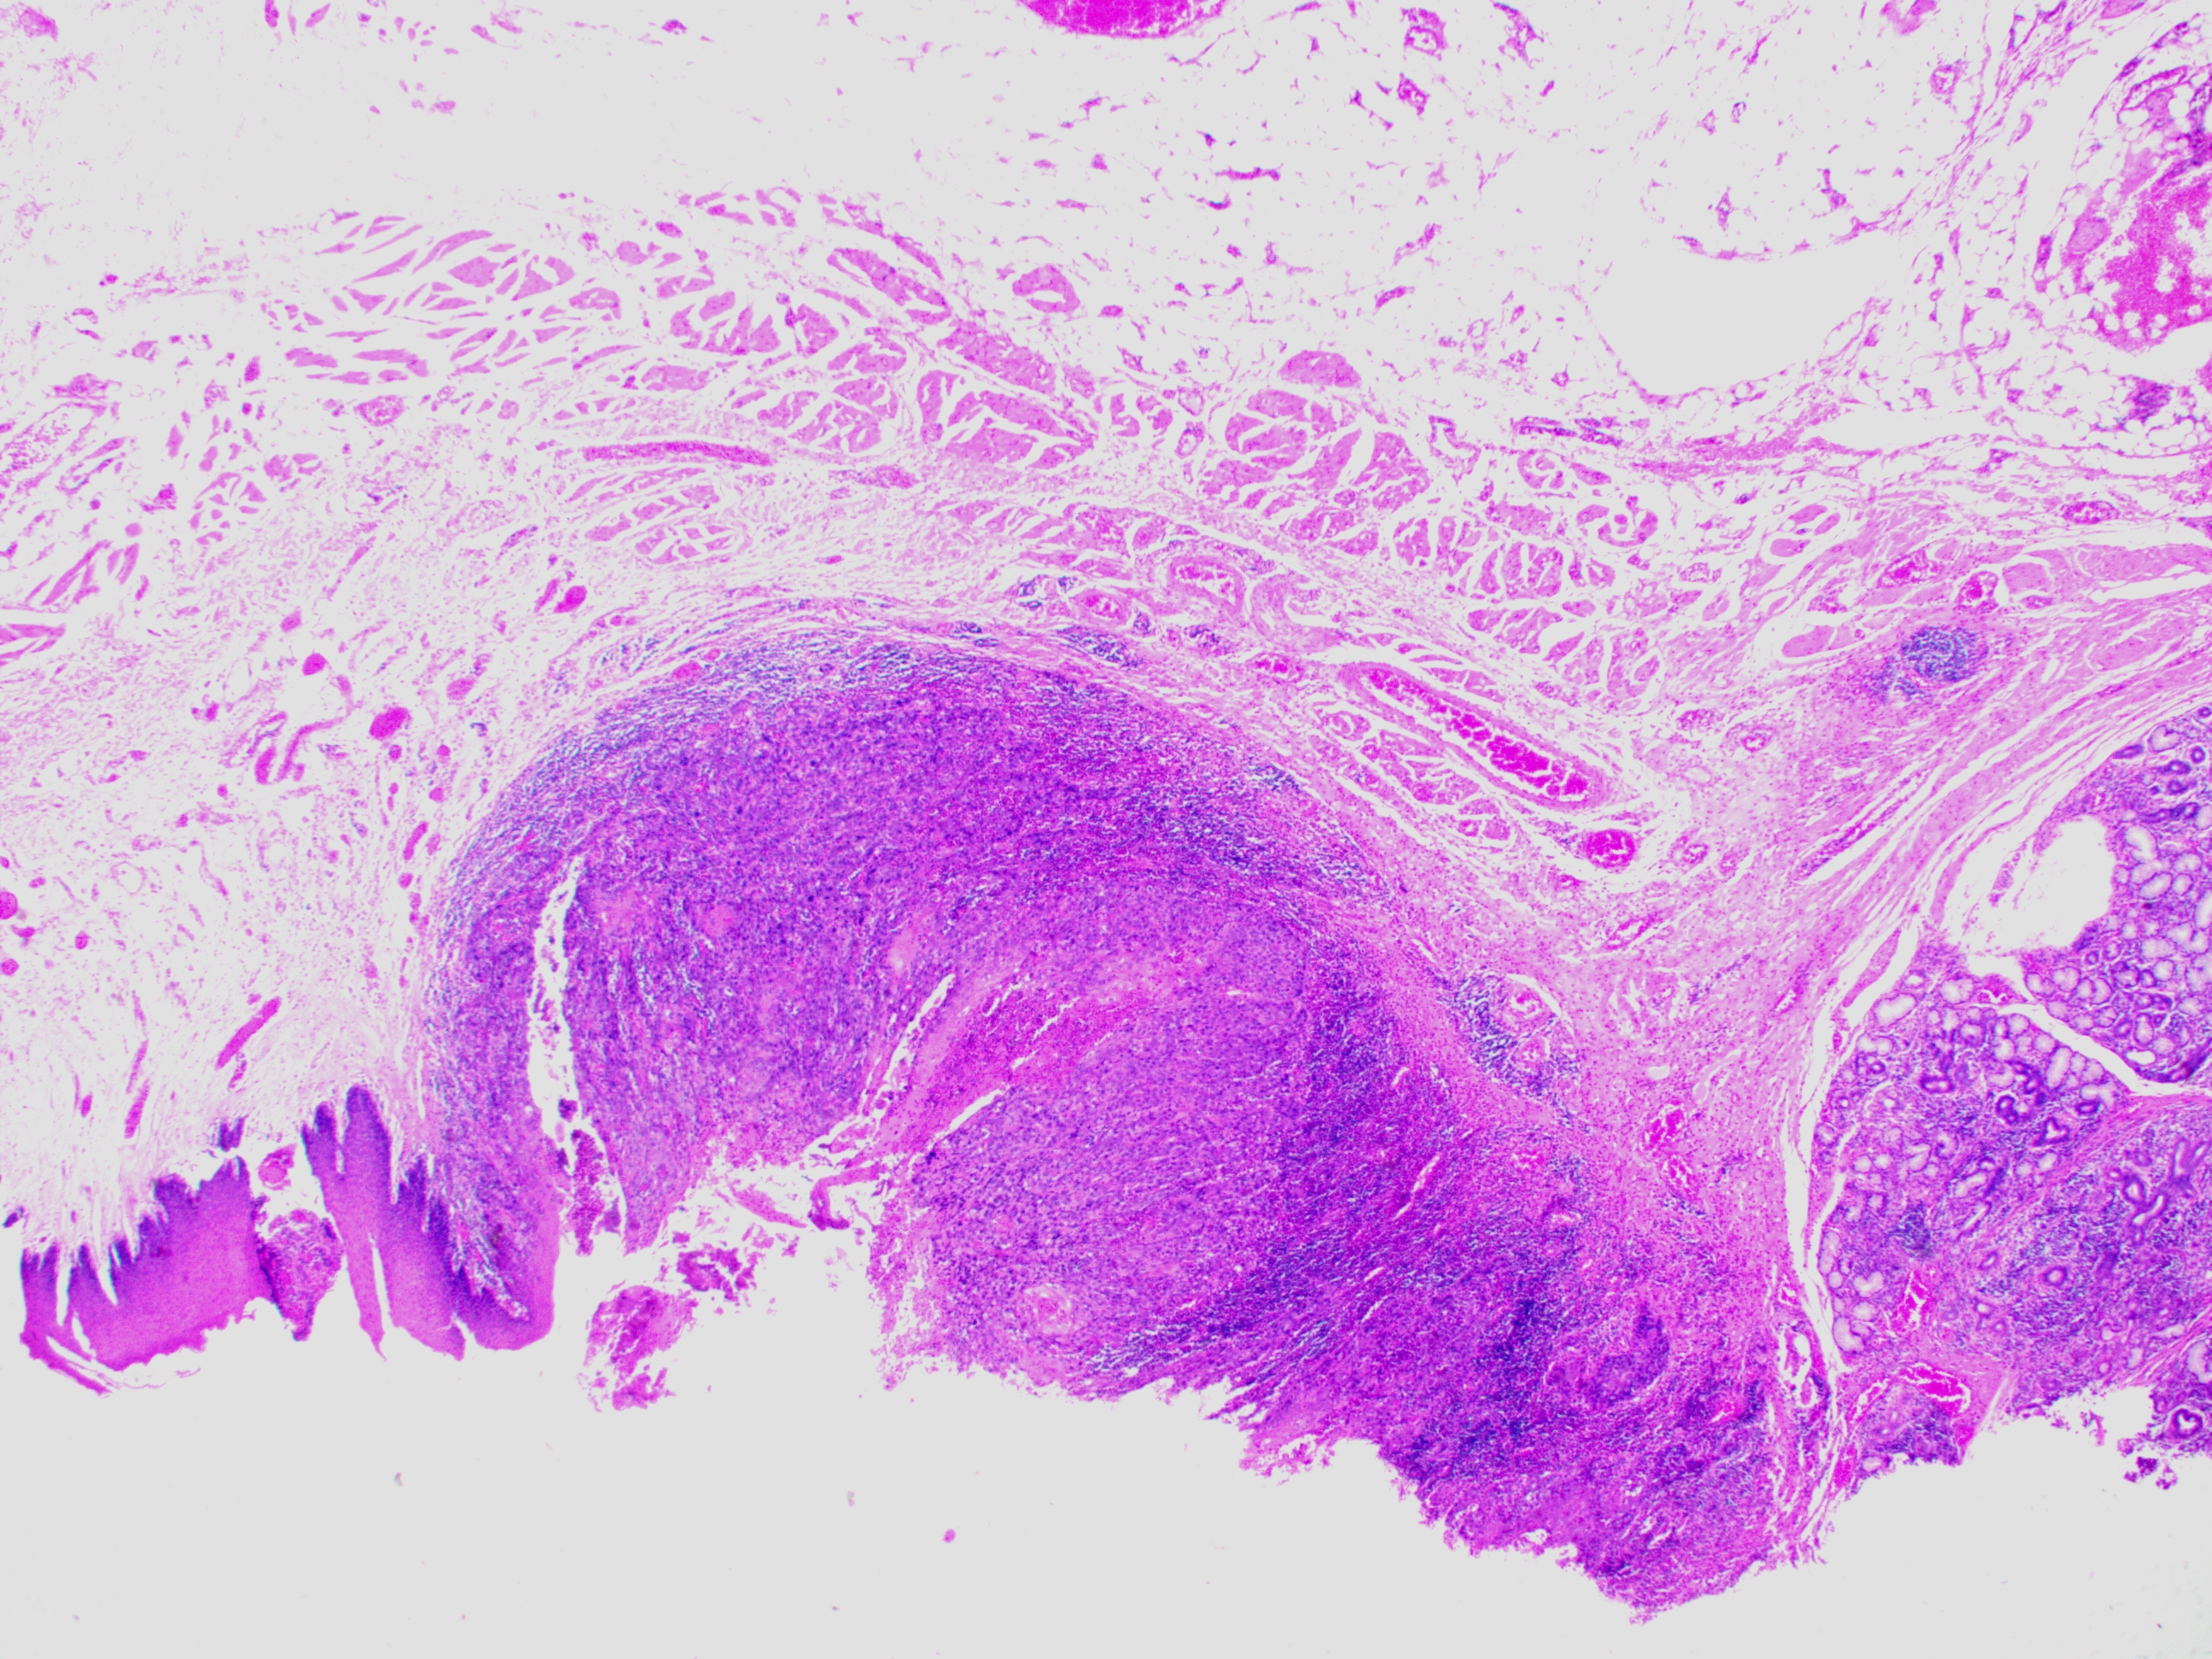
View 1: 2× objective.
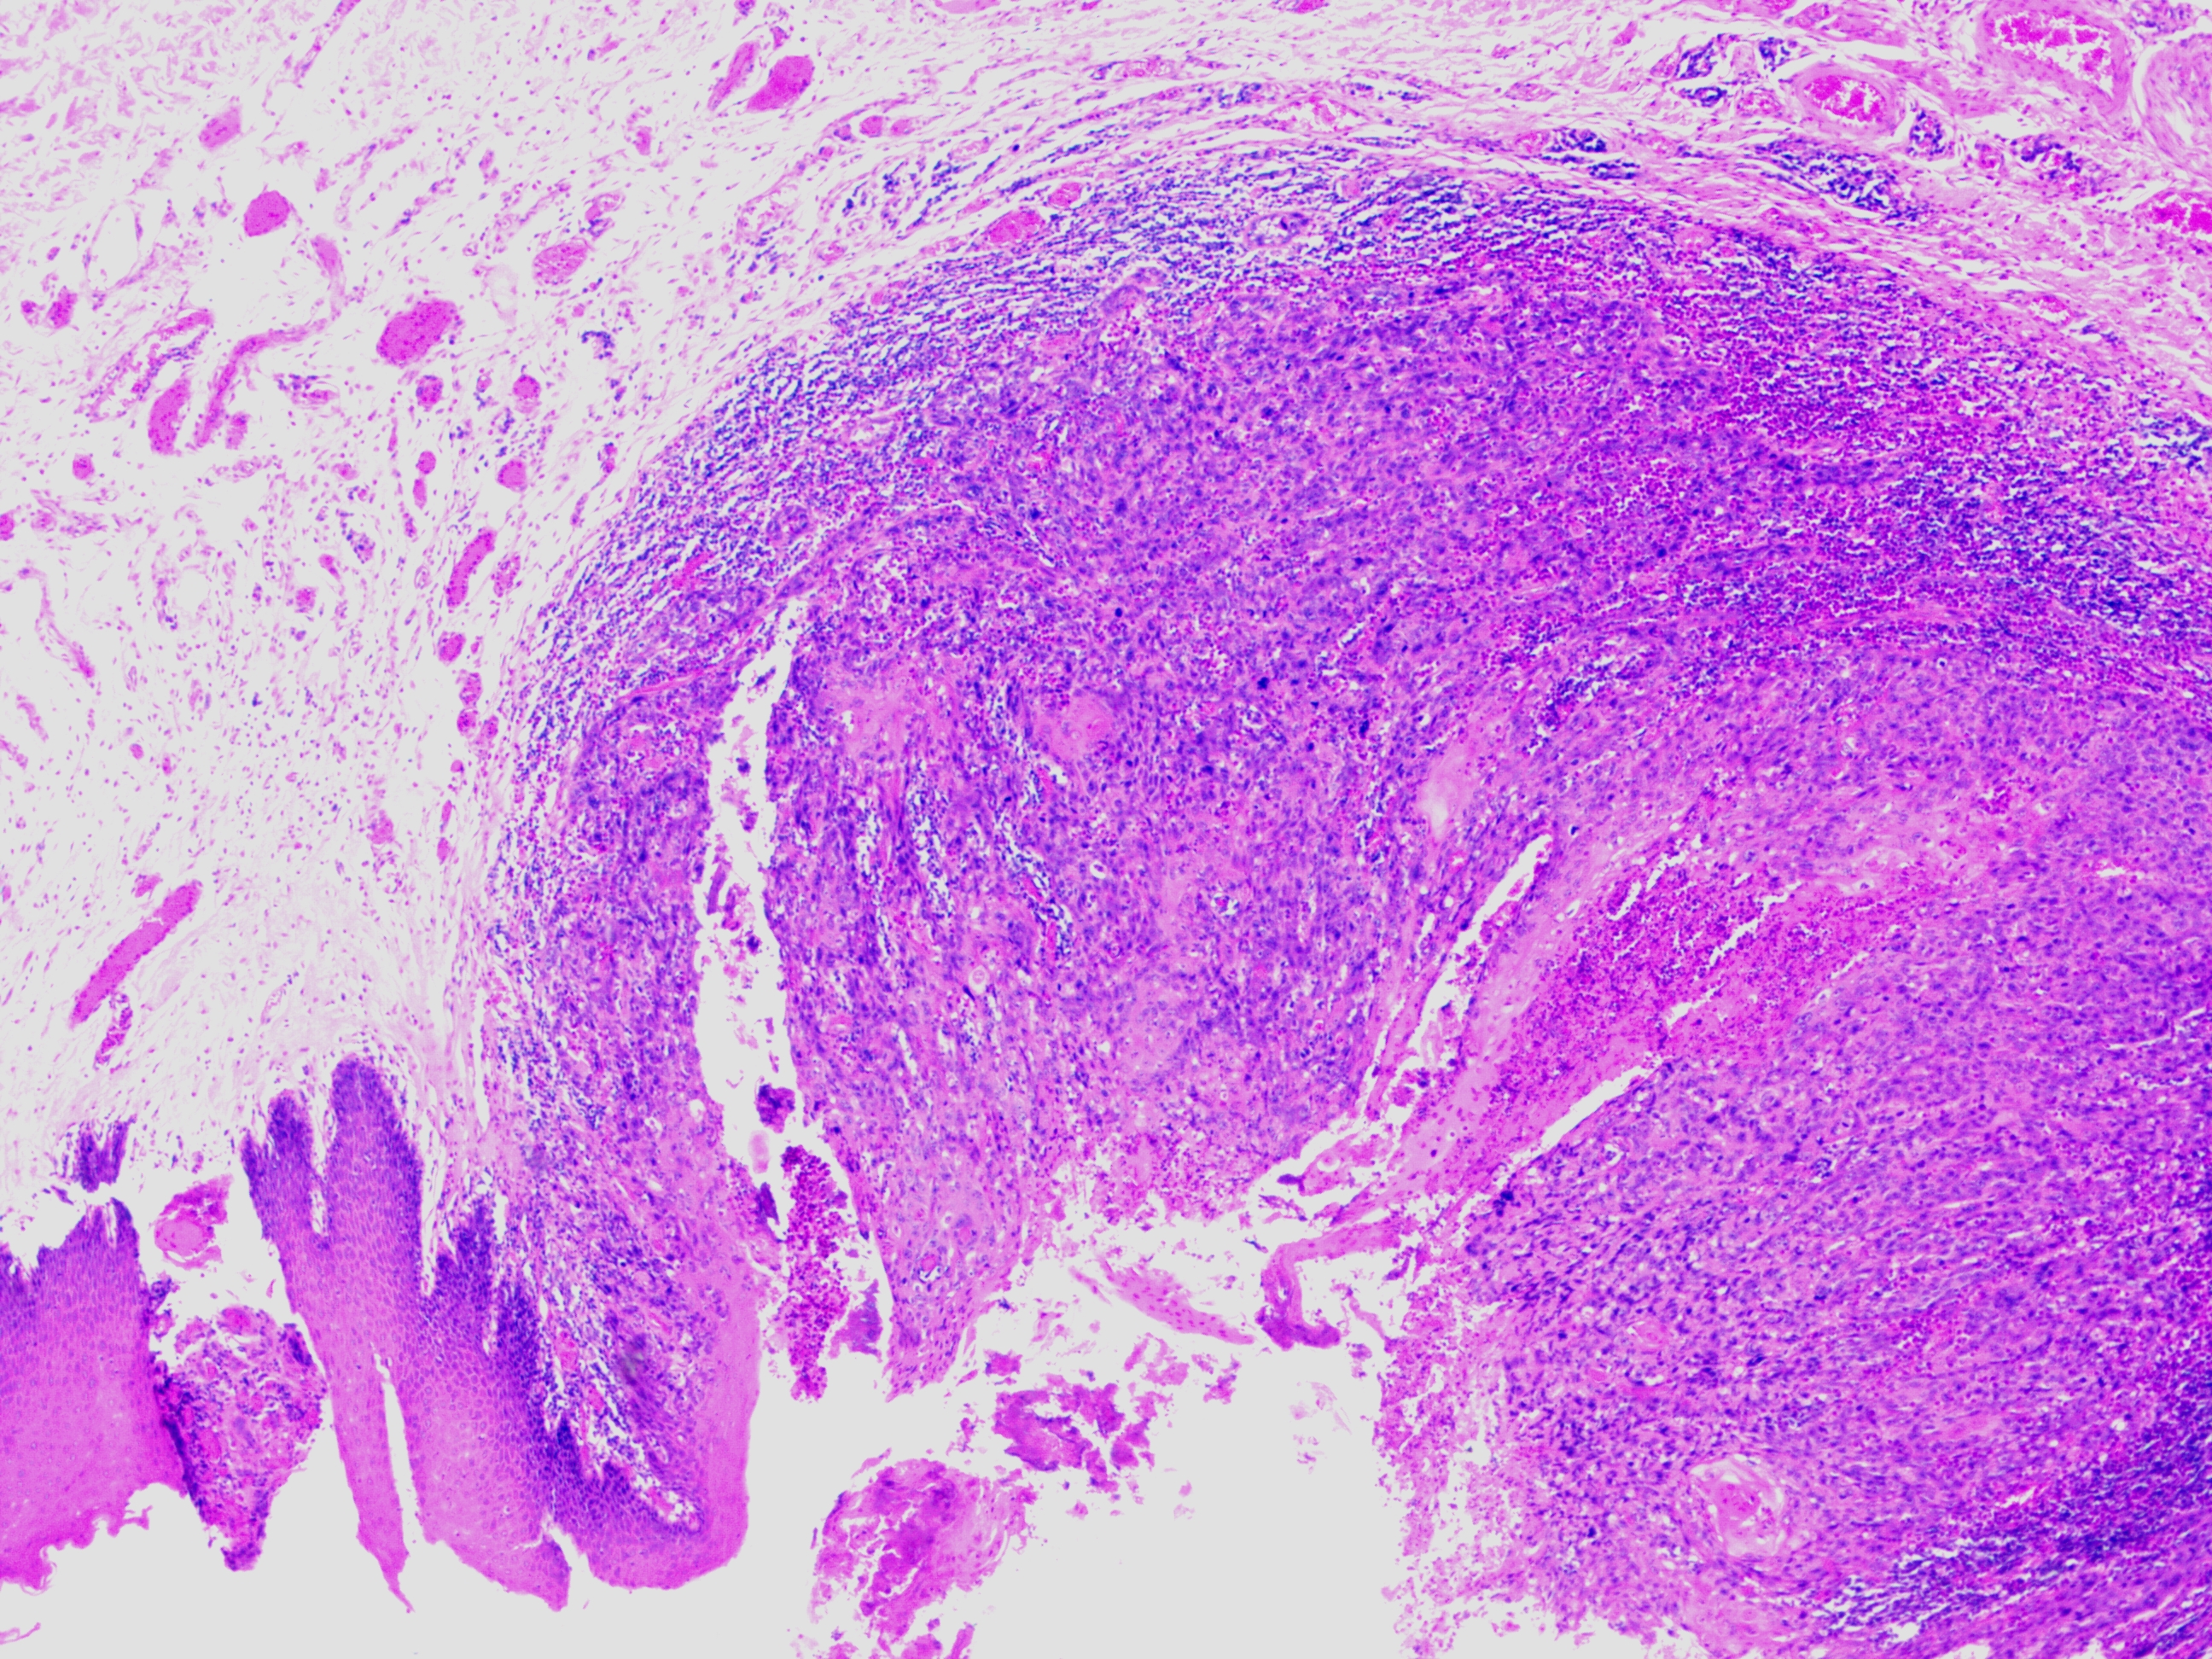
View 2: 4× objective.
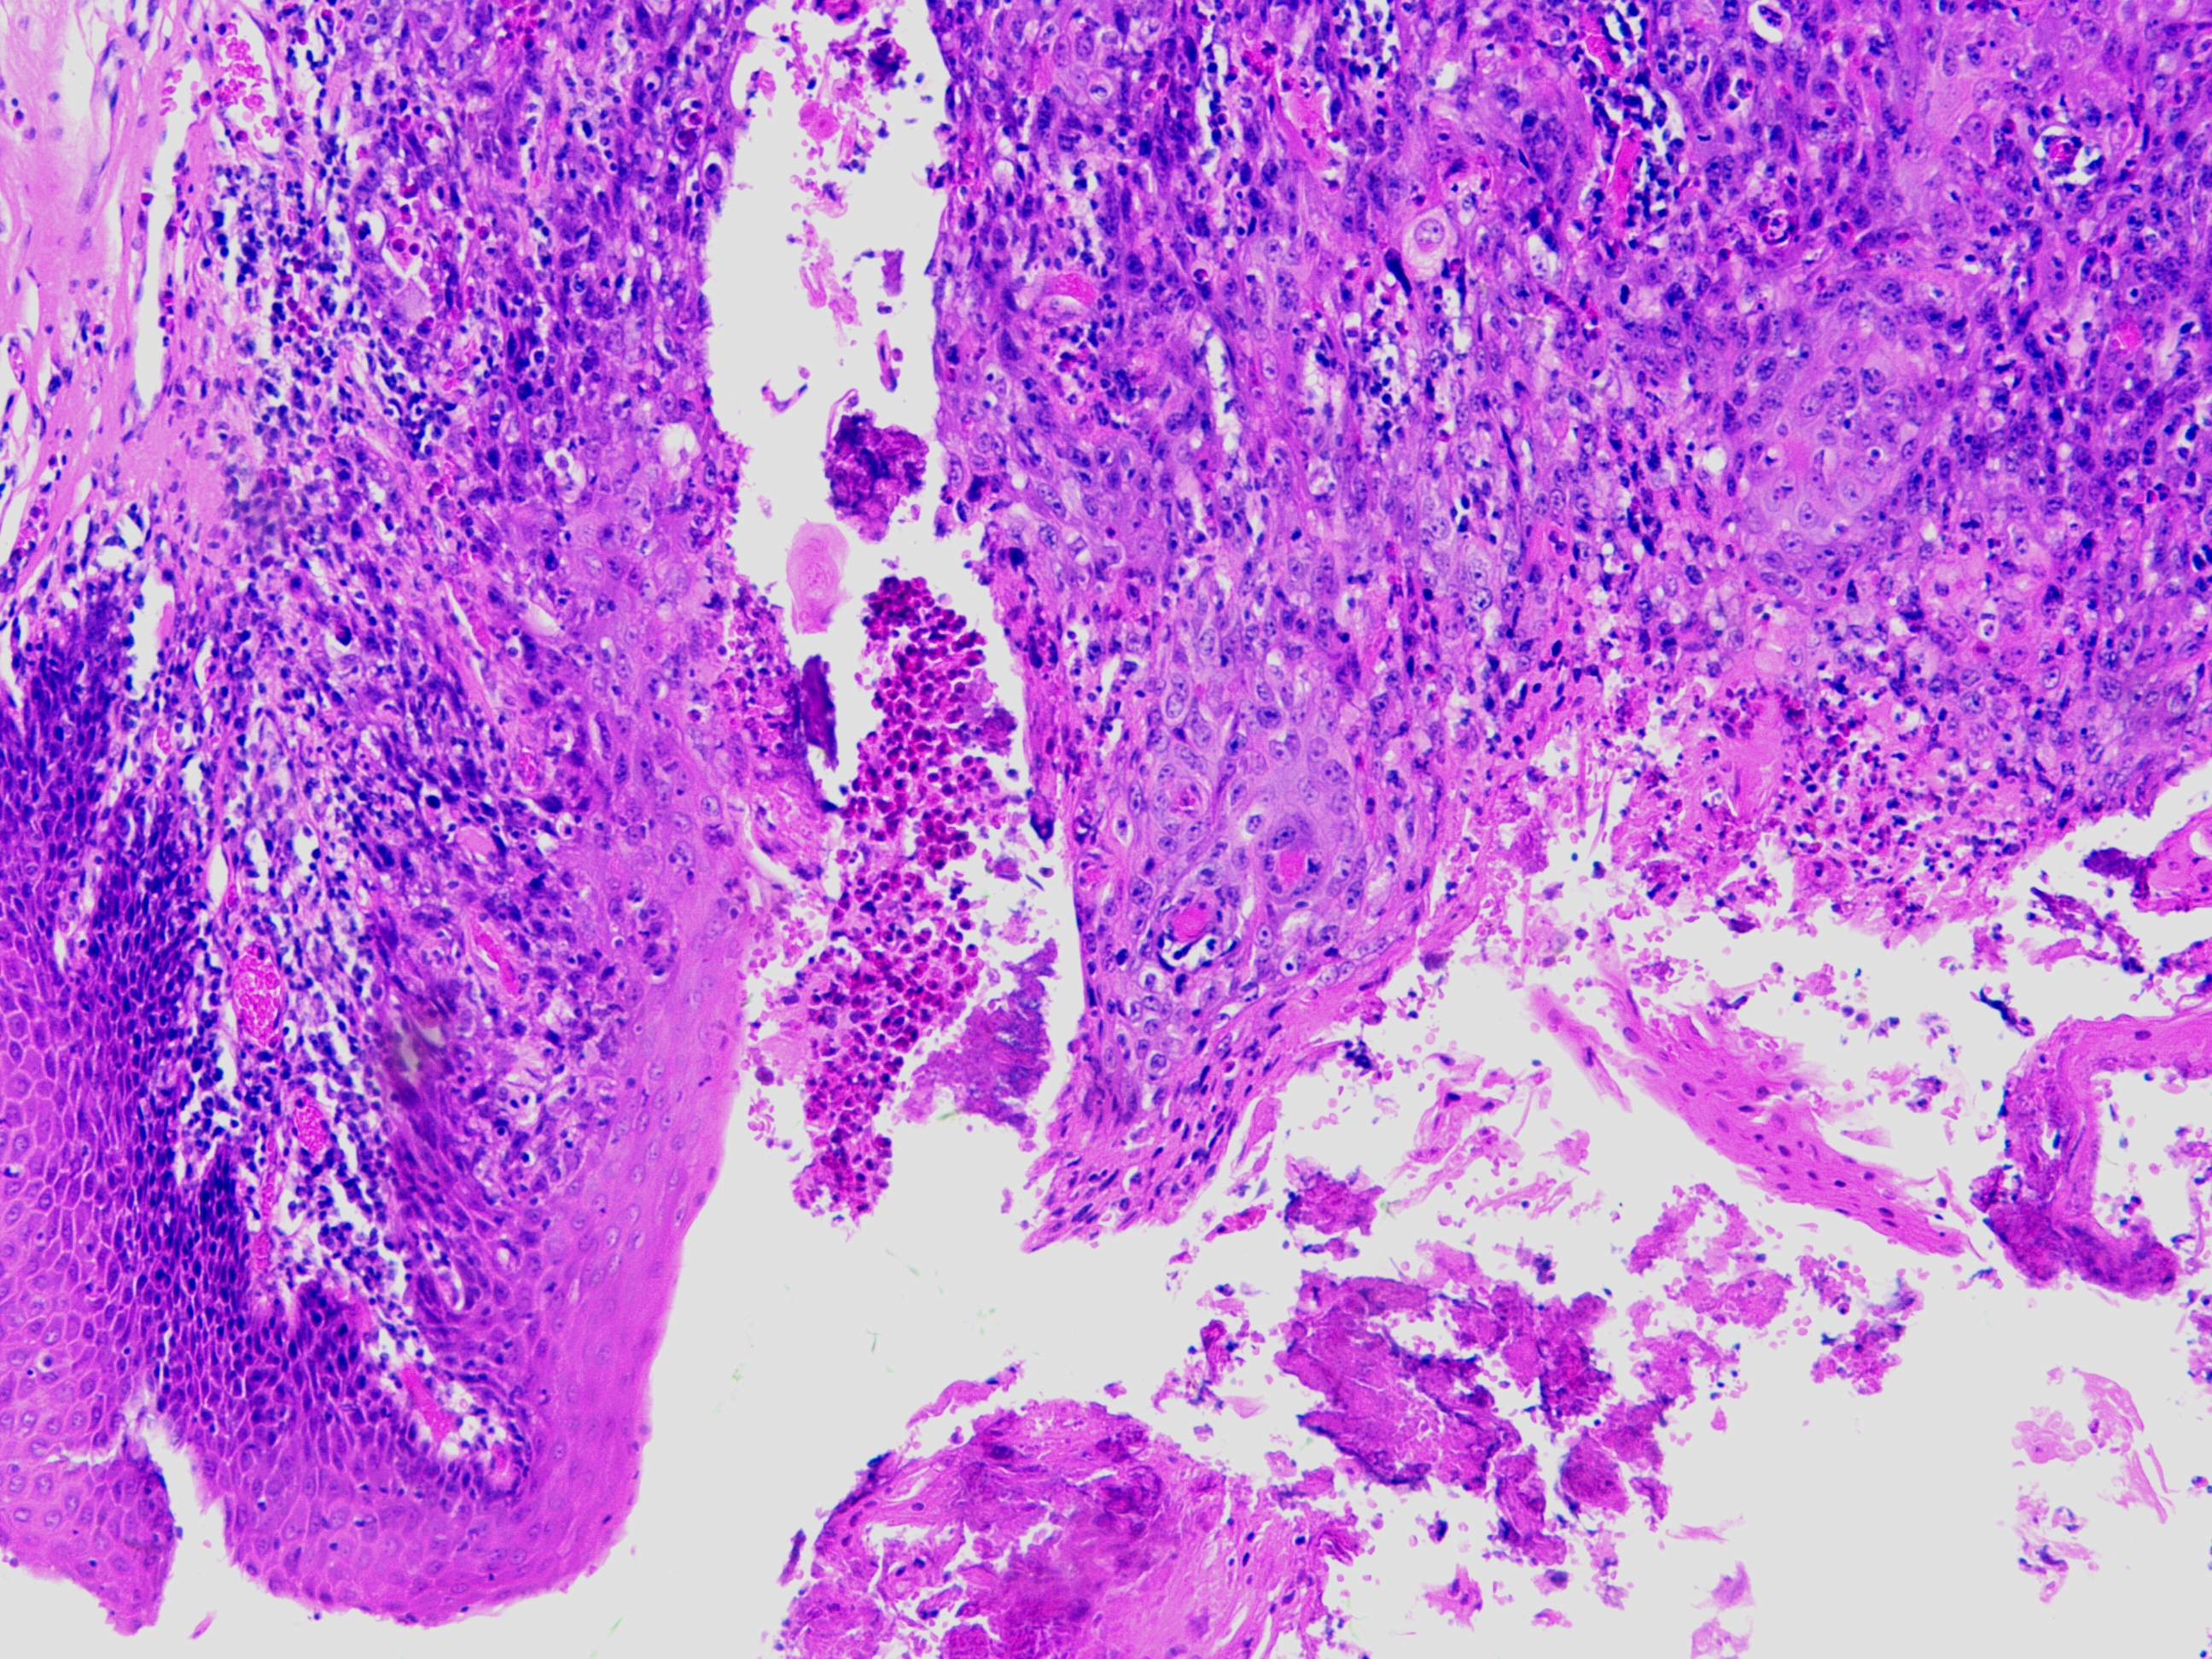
View 3: 10× objective.
H&E-stained tissue from a patient who had surgery for a lesion of the gingiva or jaw. The photos show the tumor.
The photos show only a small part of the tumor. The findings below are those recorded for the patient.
Pathology gave a diagnosis of moderately differentiated oral squamous cell carcinoma. The record notes metastasis to head and neck lymph nodes. The record shows no perineural invasion or intravascular tumor emboli. The surgical margin was recorded as clear of tumor.